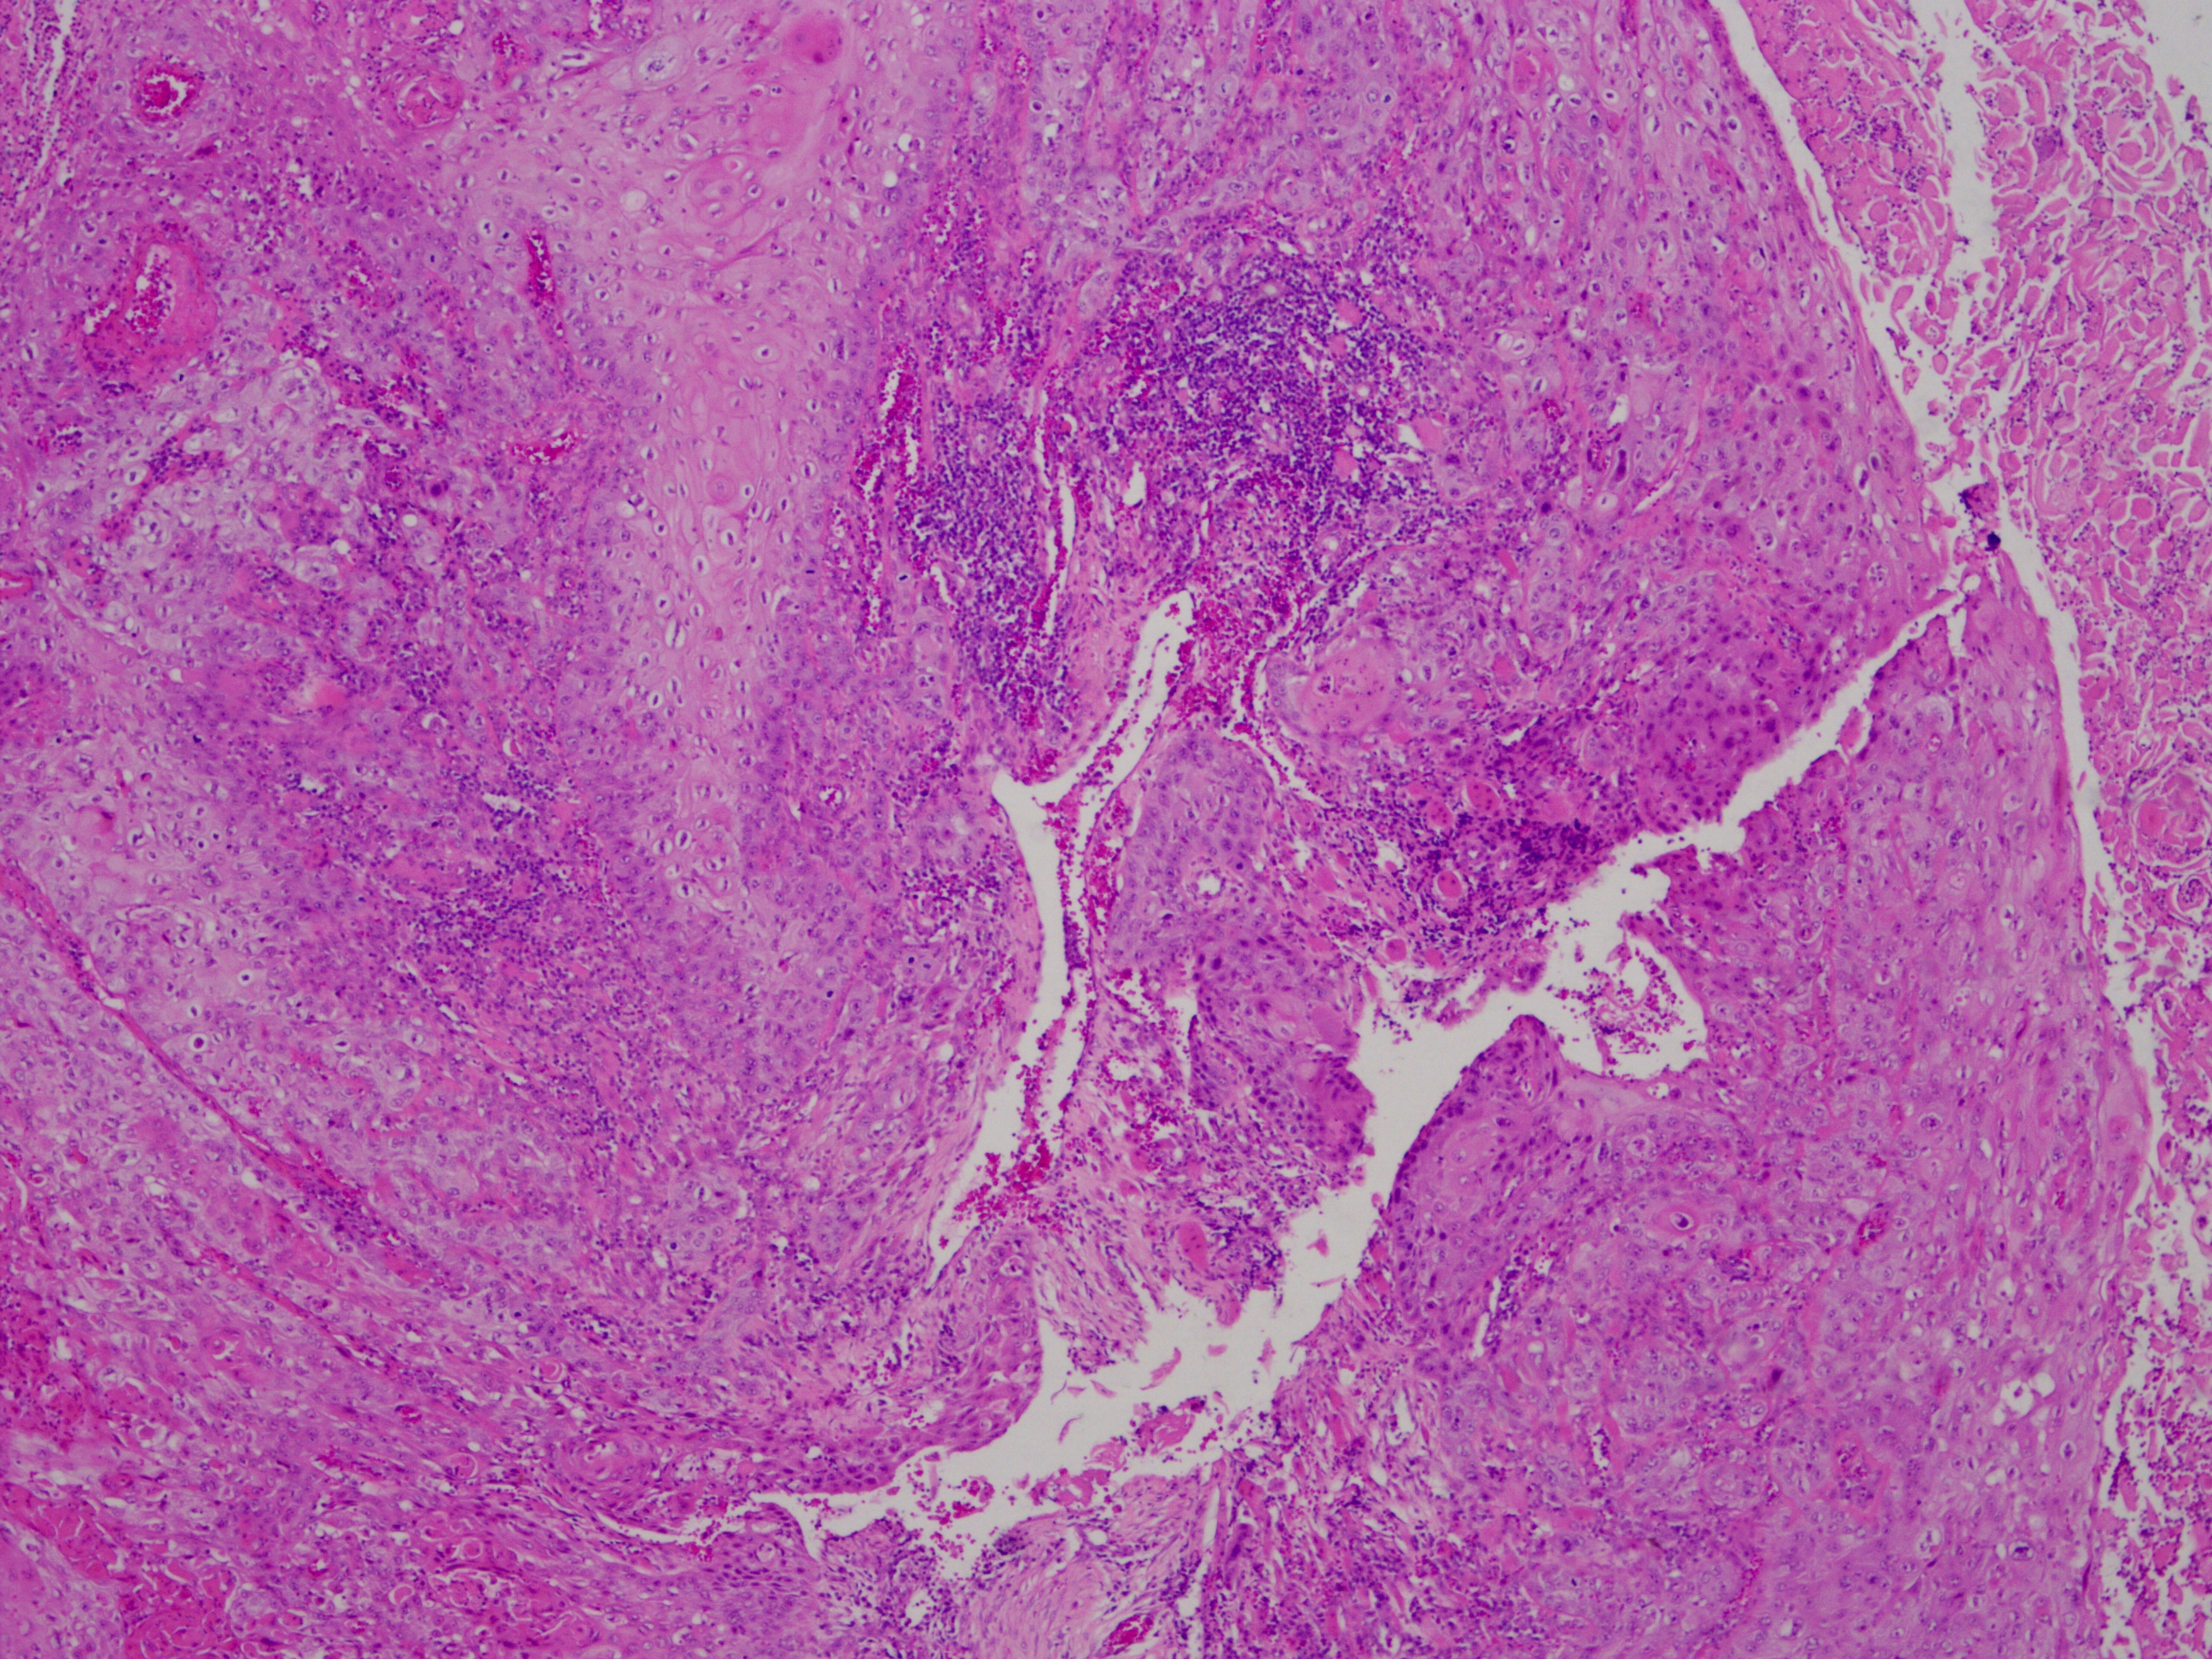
View 1: original magnification ×40.
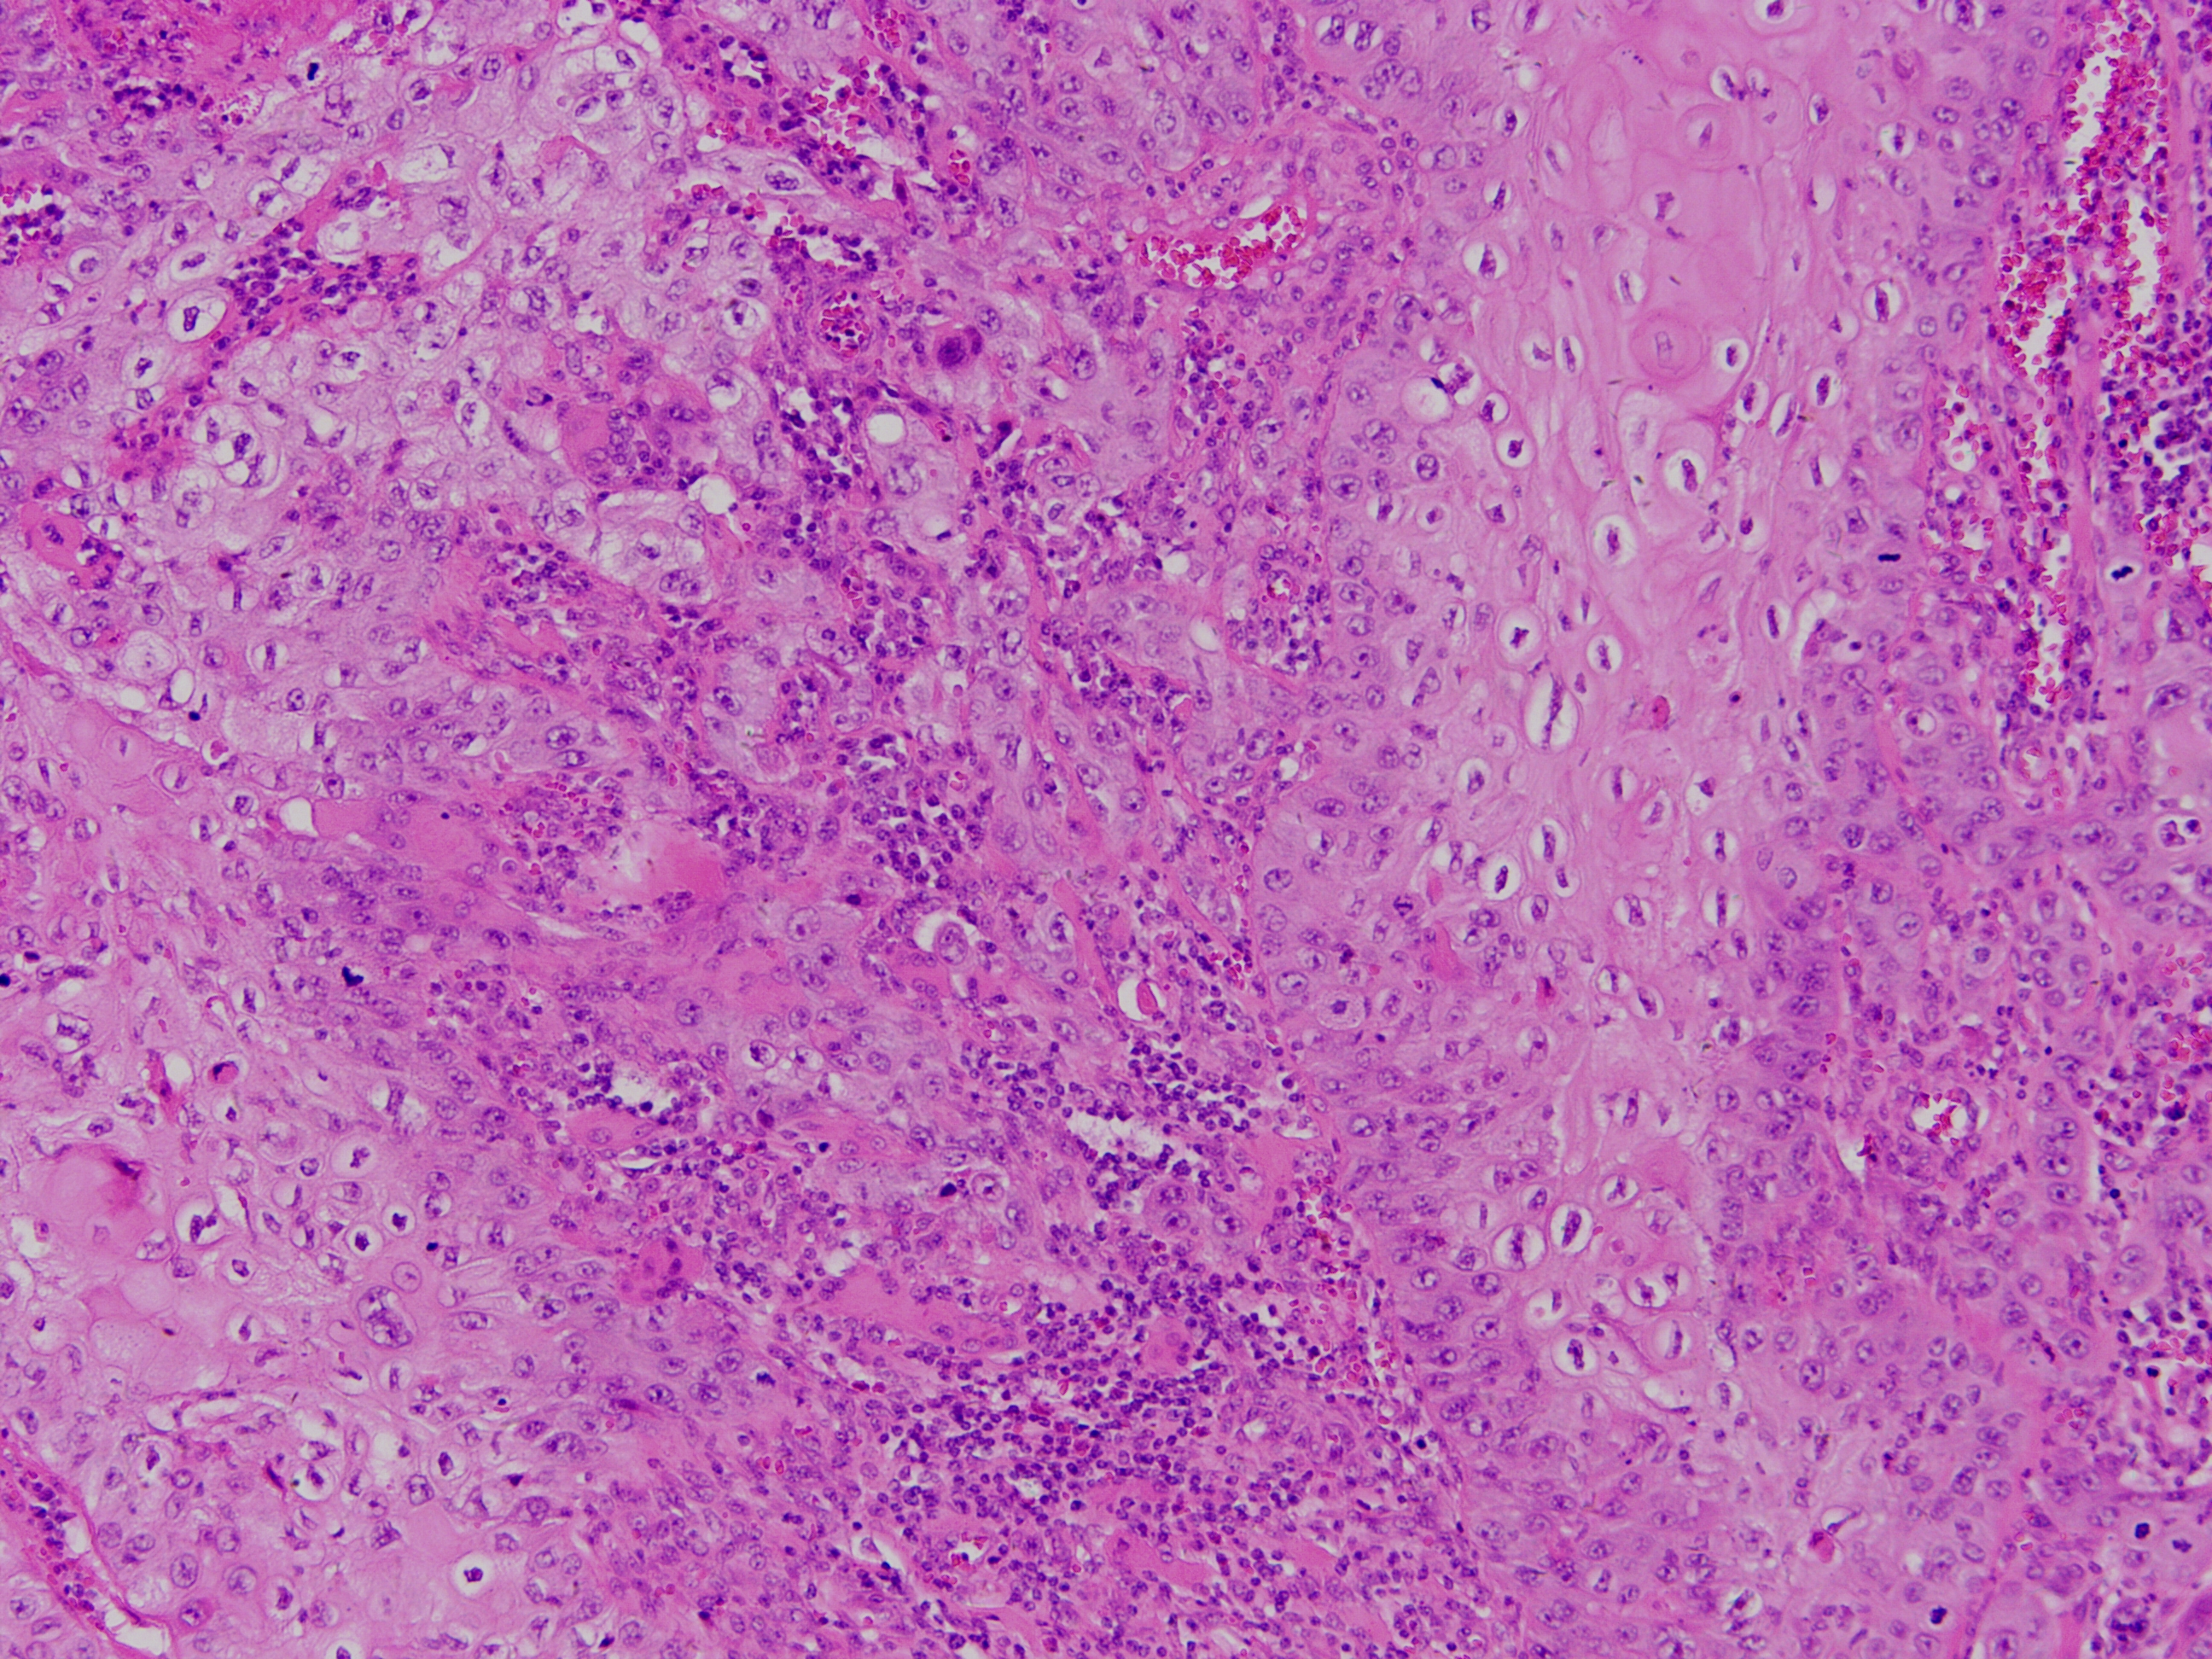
View 2: original magnification ×100.
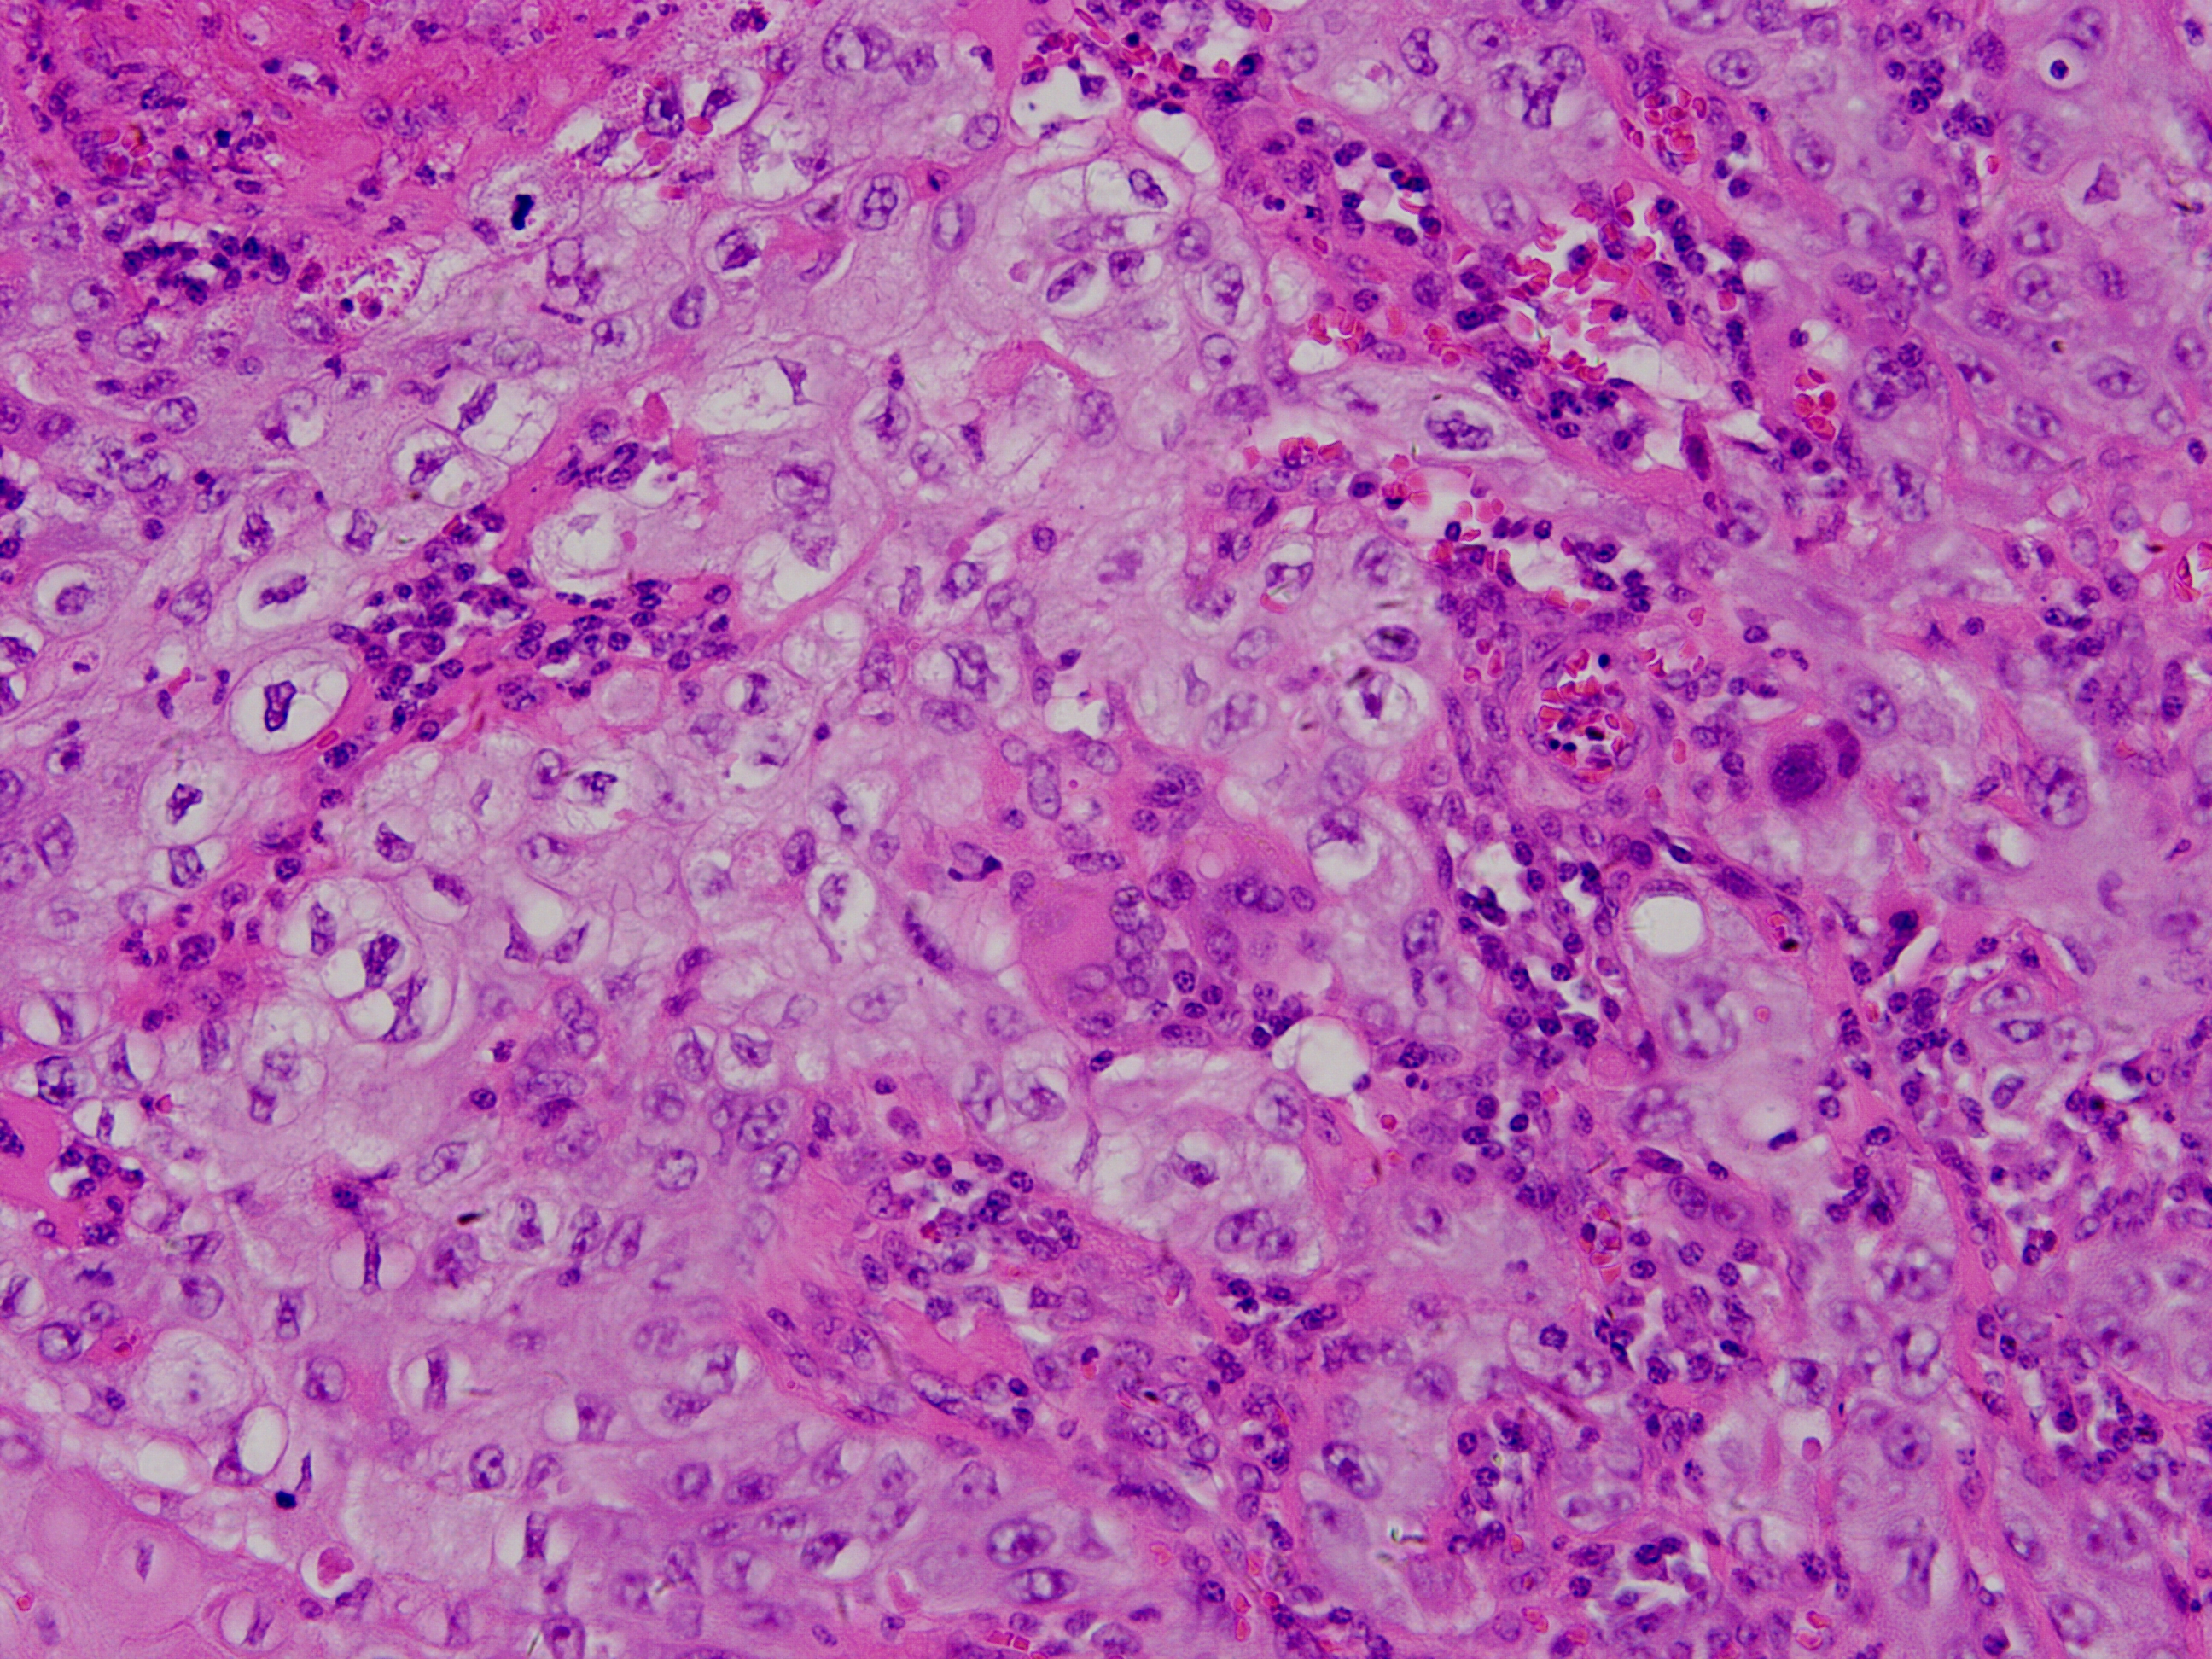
View 3: original magnification ×200.
Histology of a lesion of the tongue (H&E). The pathologist photographed the center of the lesion.
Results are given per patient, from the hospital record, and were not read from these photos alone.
Diagnosis: squamous cell carcinoma
Histologic grade: moderately differentiated
Vascular invasion: none recorded
Perineural invasion: none recorded
Lymph node metastasis: yes
Surgical margin: negative